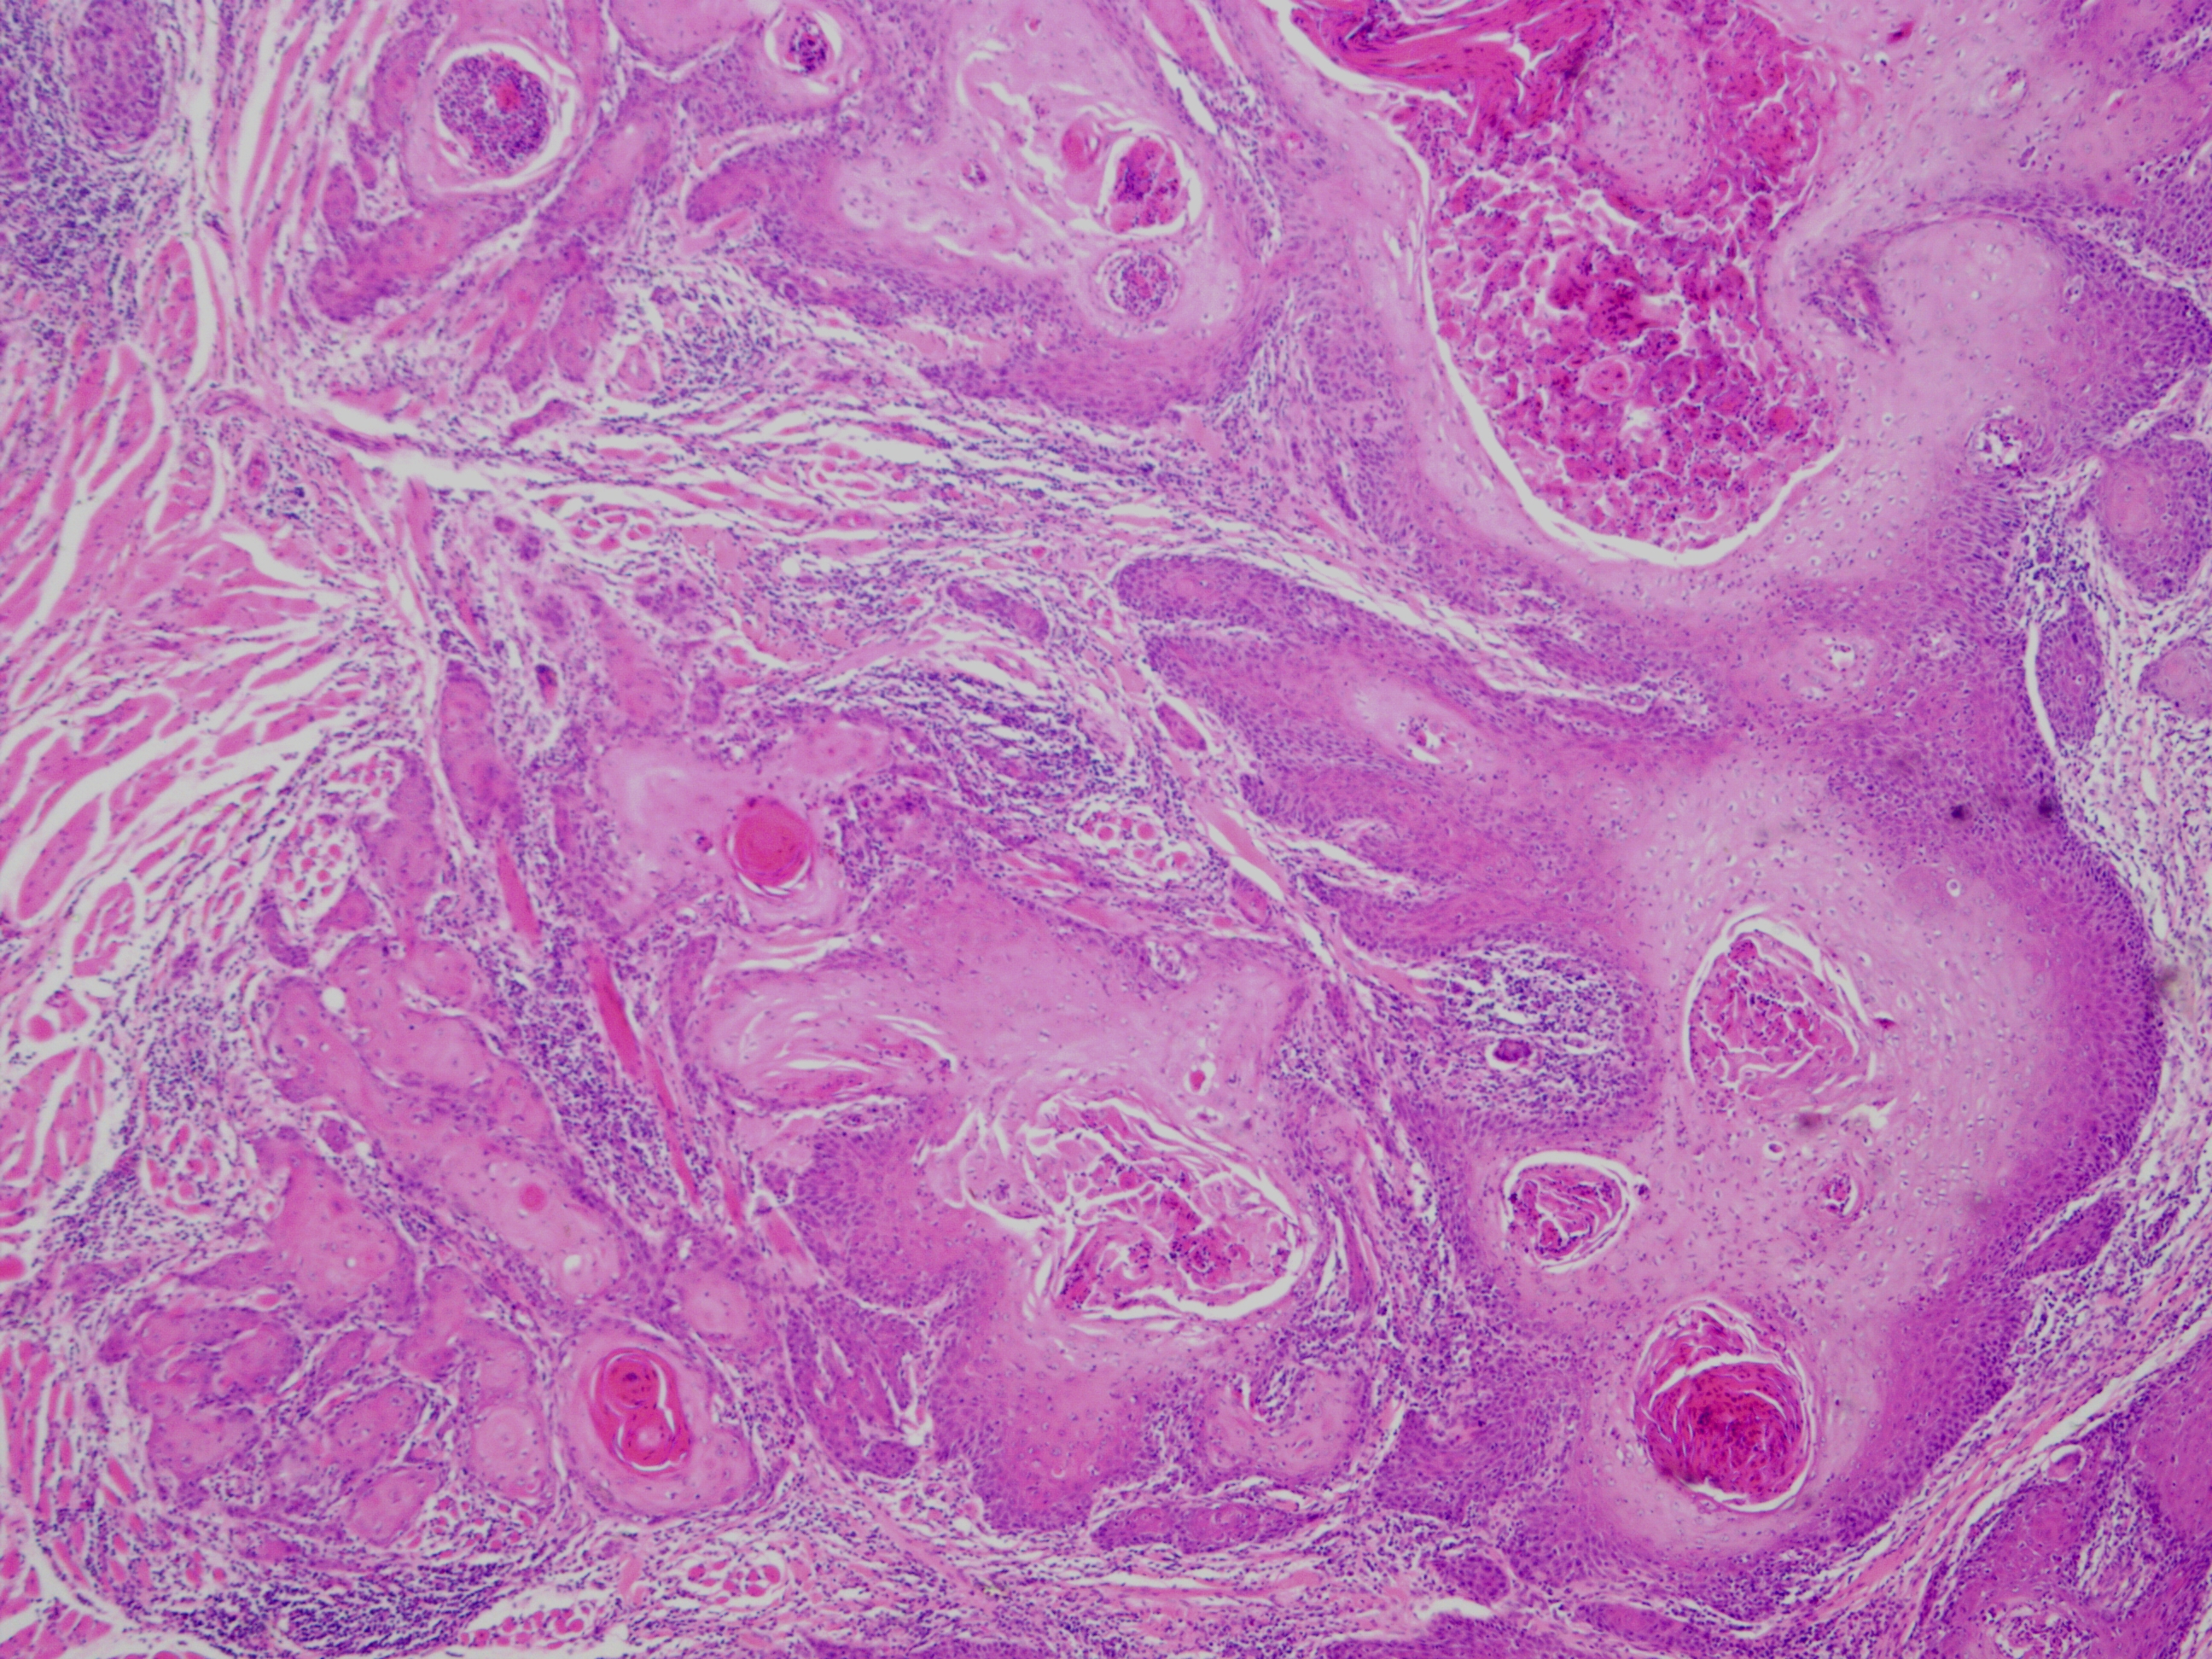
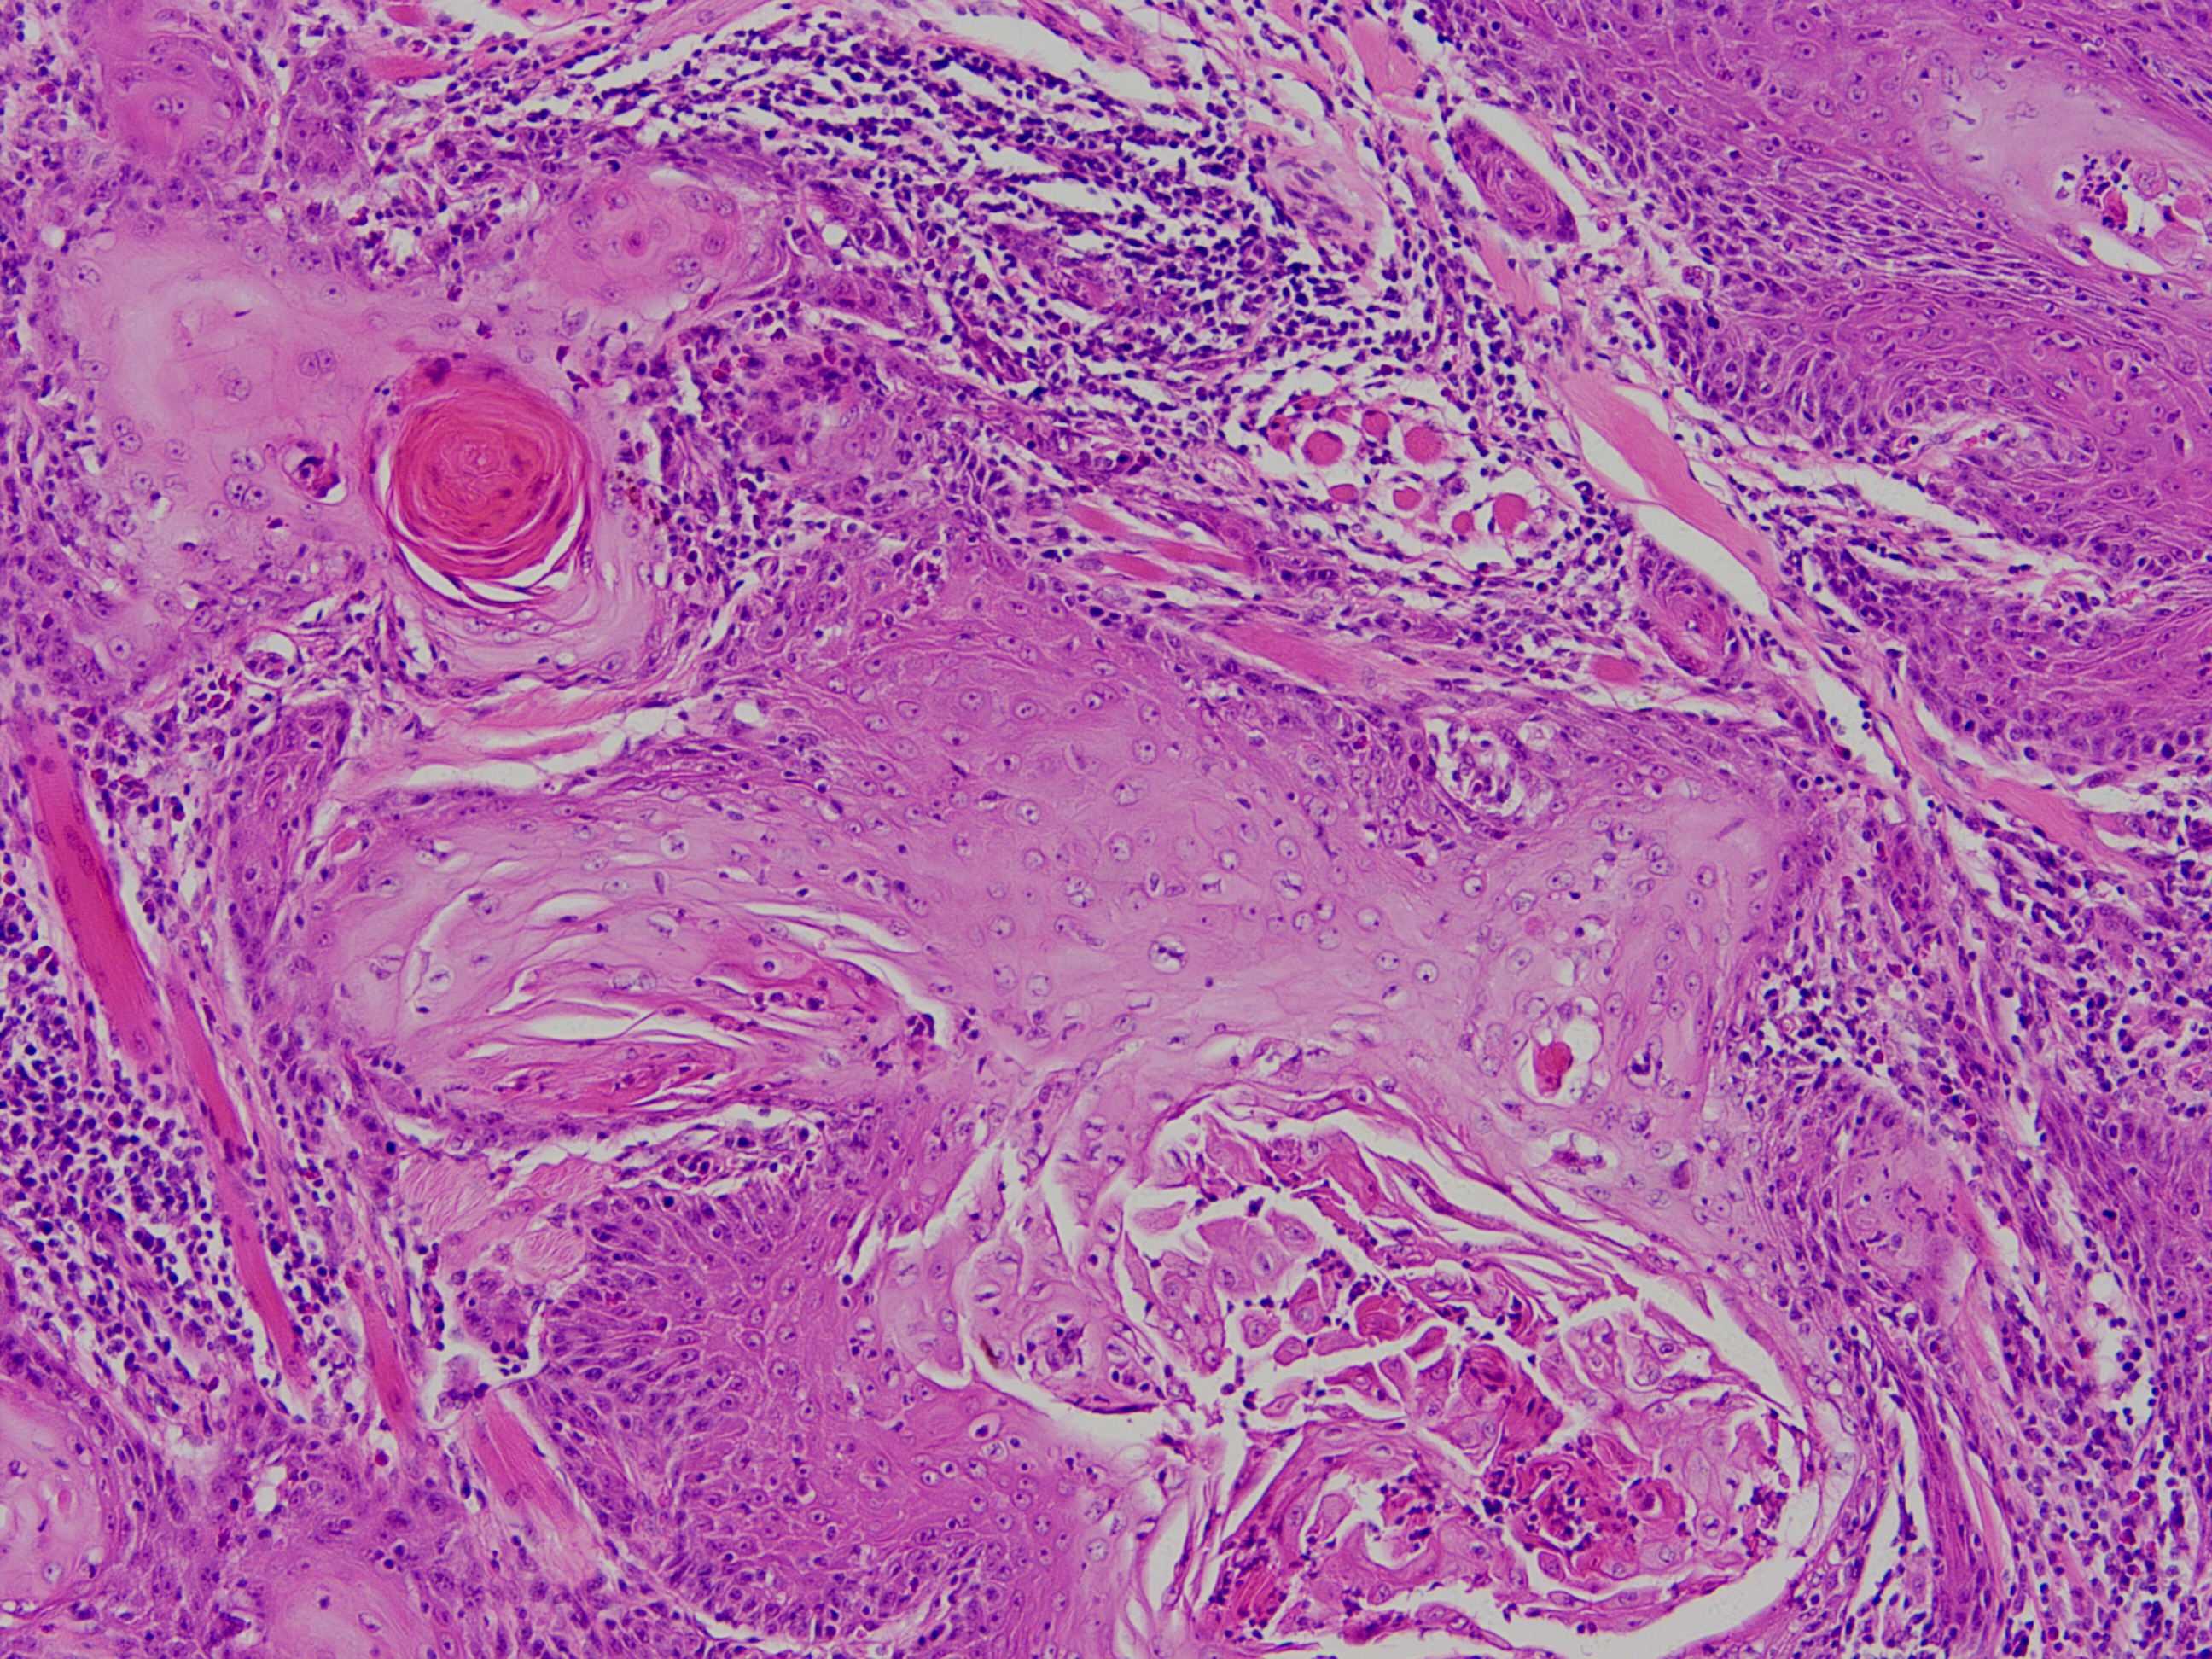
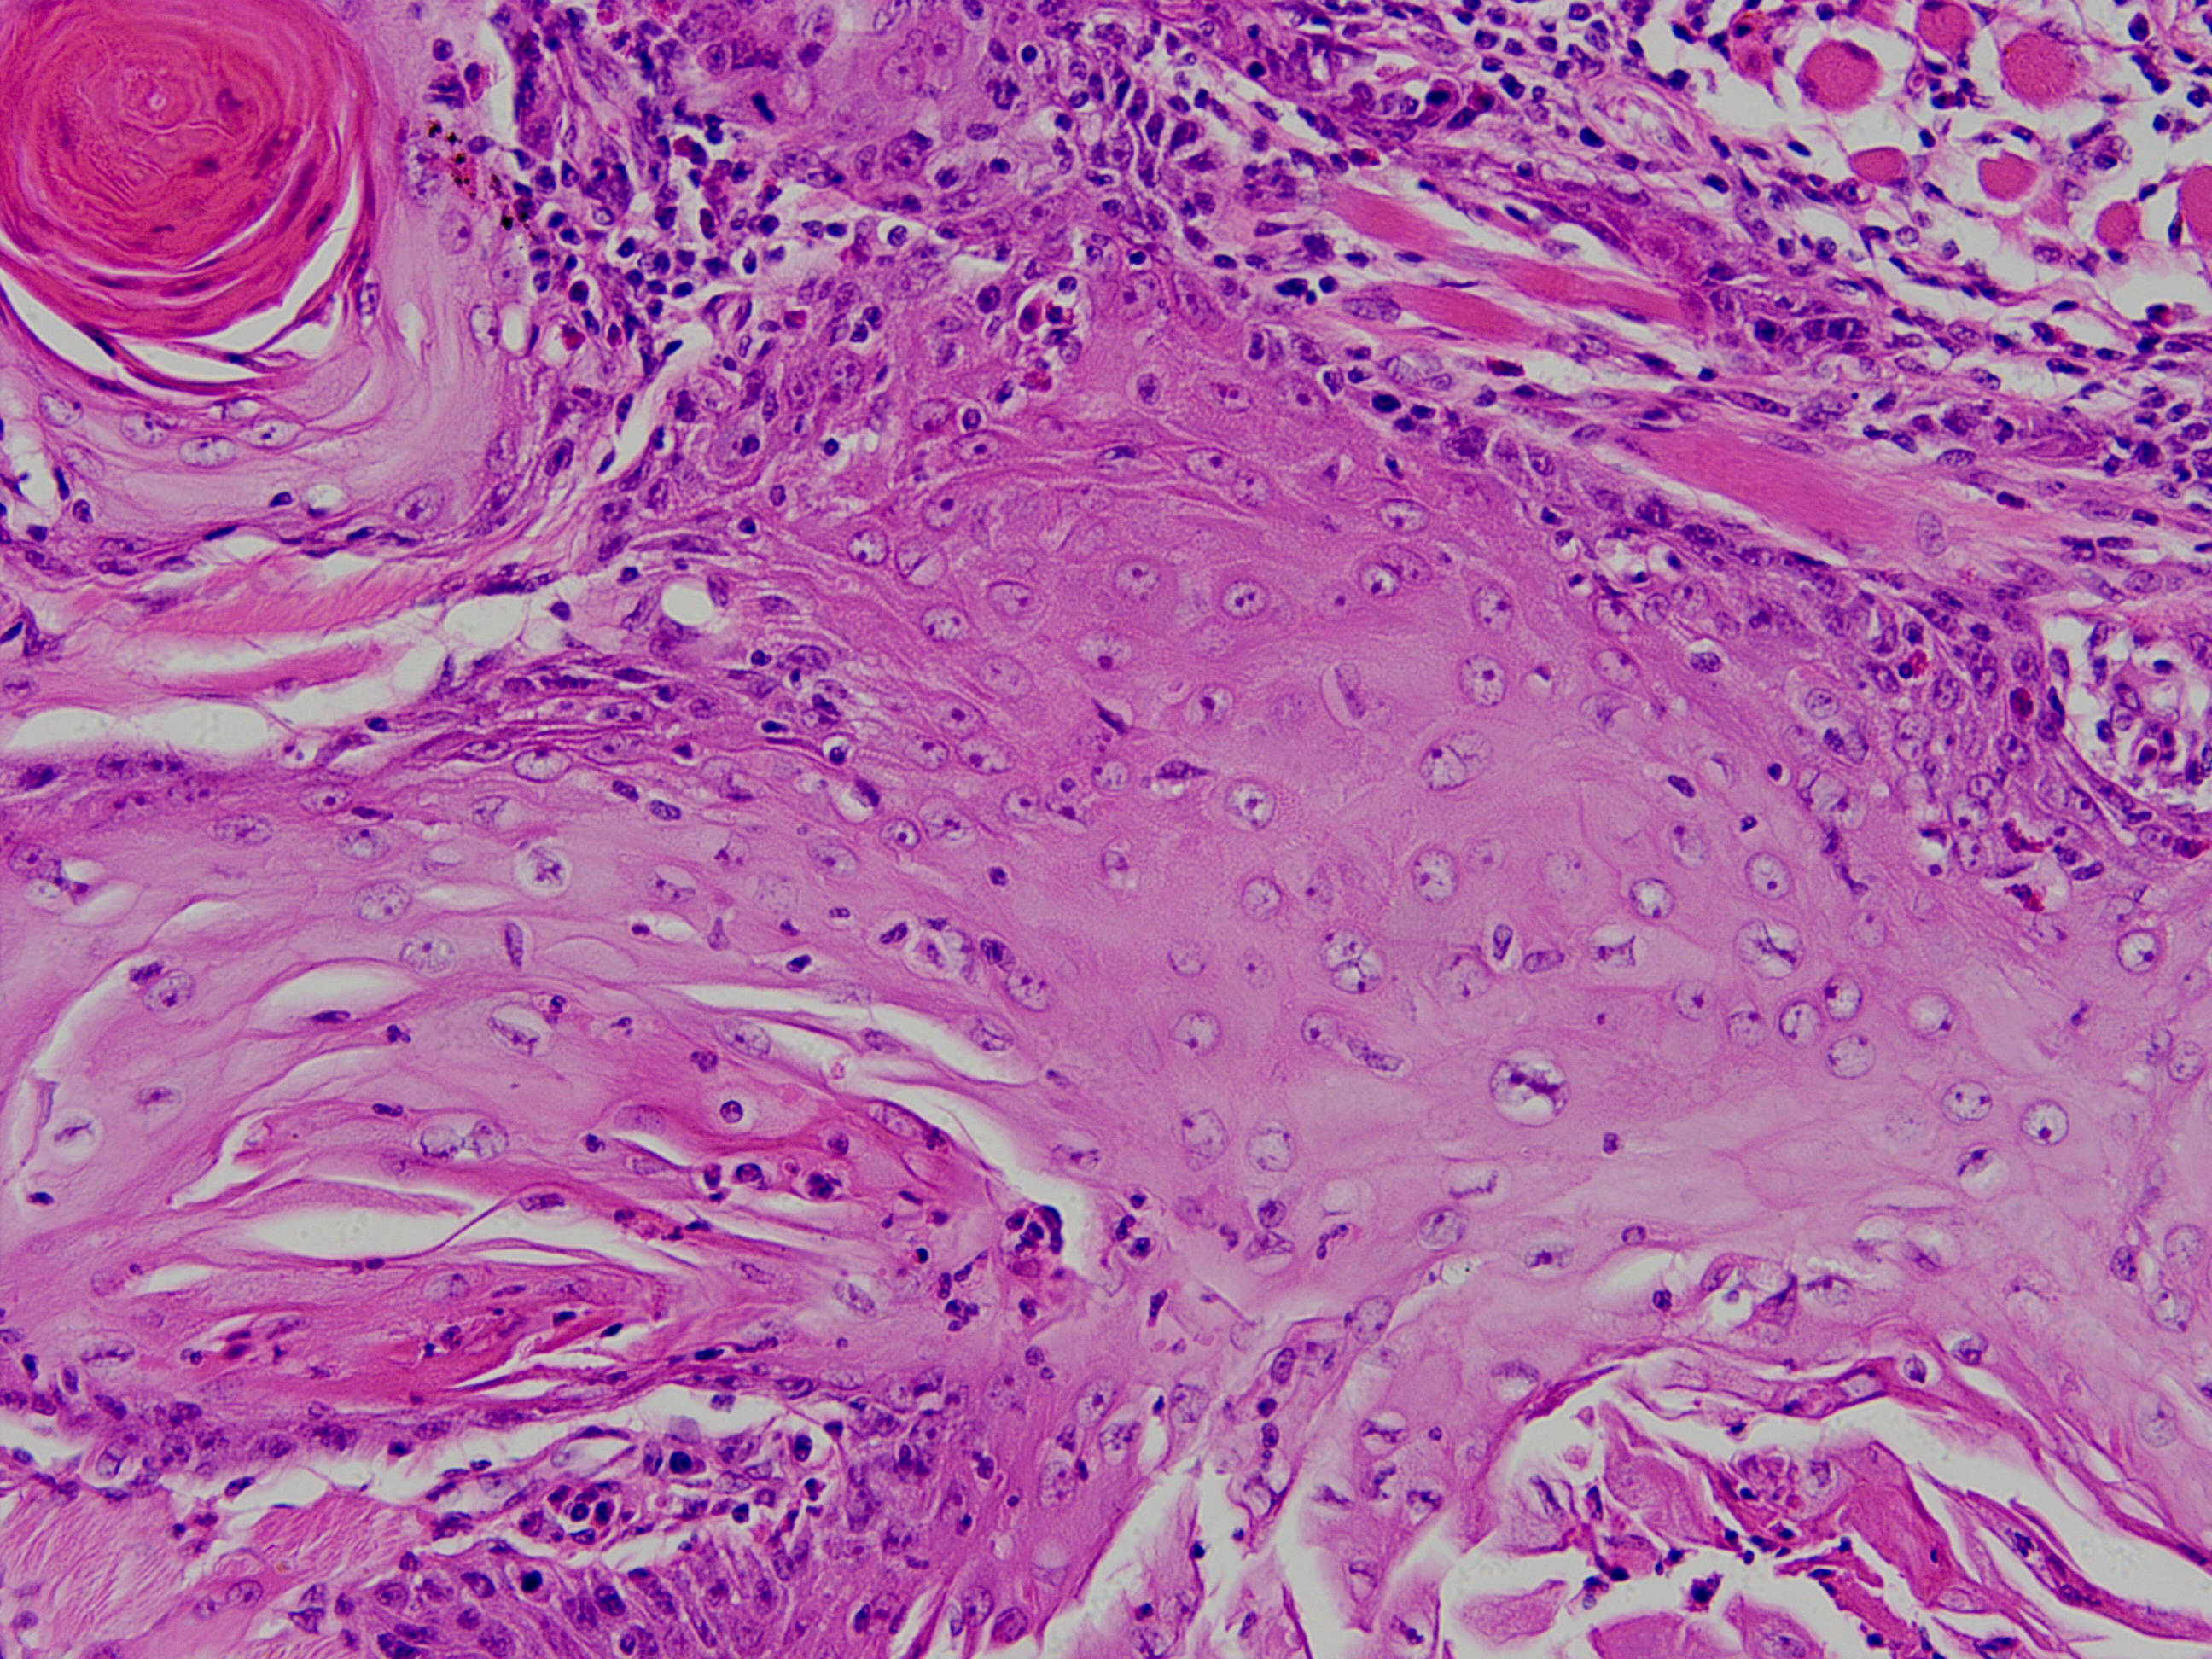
Hematoxylin and eosin section from the tongue, with the core of the tumor photographed through the microscope at total magnifications of 40×, 100× and 200×, in that order.
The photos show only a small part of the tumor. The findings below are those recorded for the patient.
The patient's tumor was reported as squamous cell carcinoma (SCC), well differentiated. No evidence of vascular invasion, perineural invasion or lymph node metastasis is recorded. The resection margin was recorded as clear of tumor.